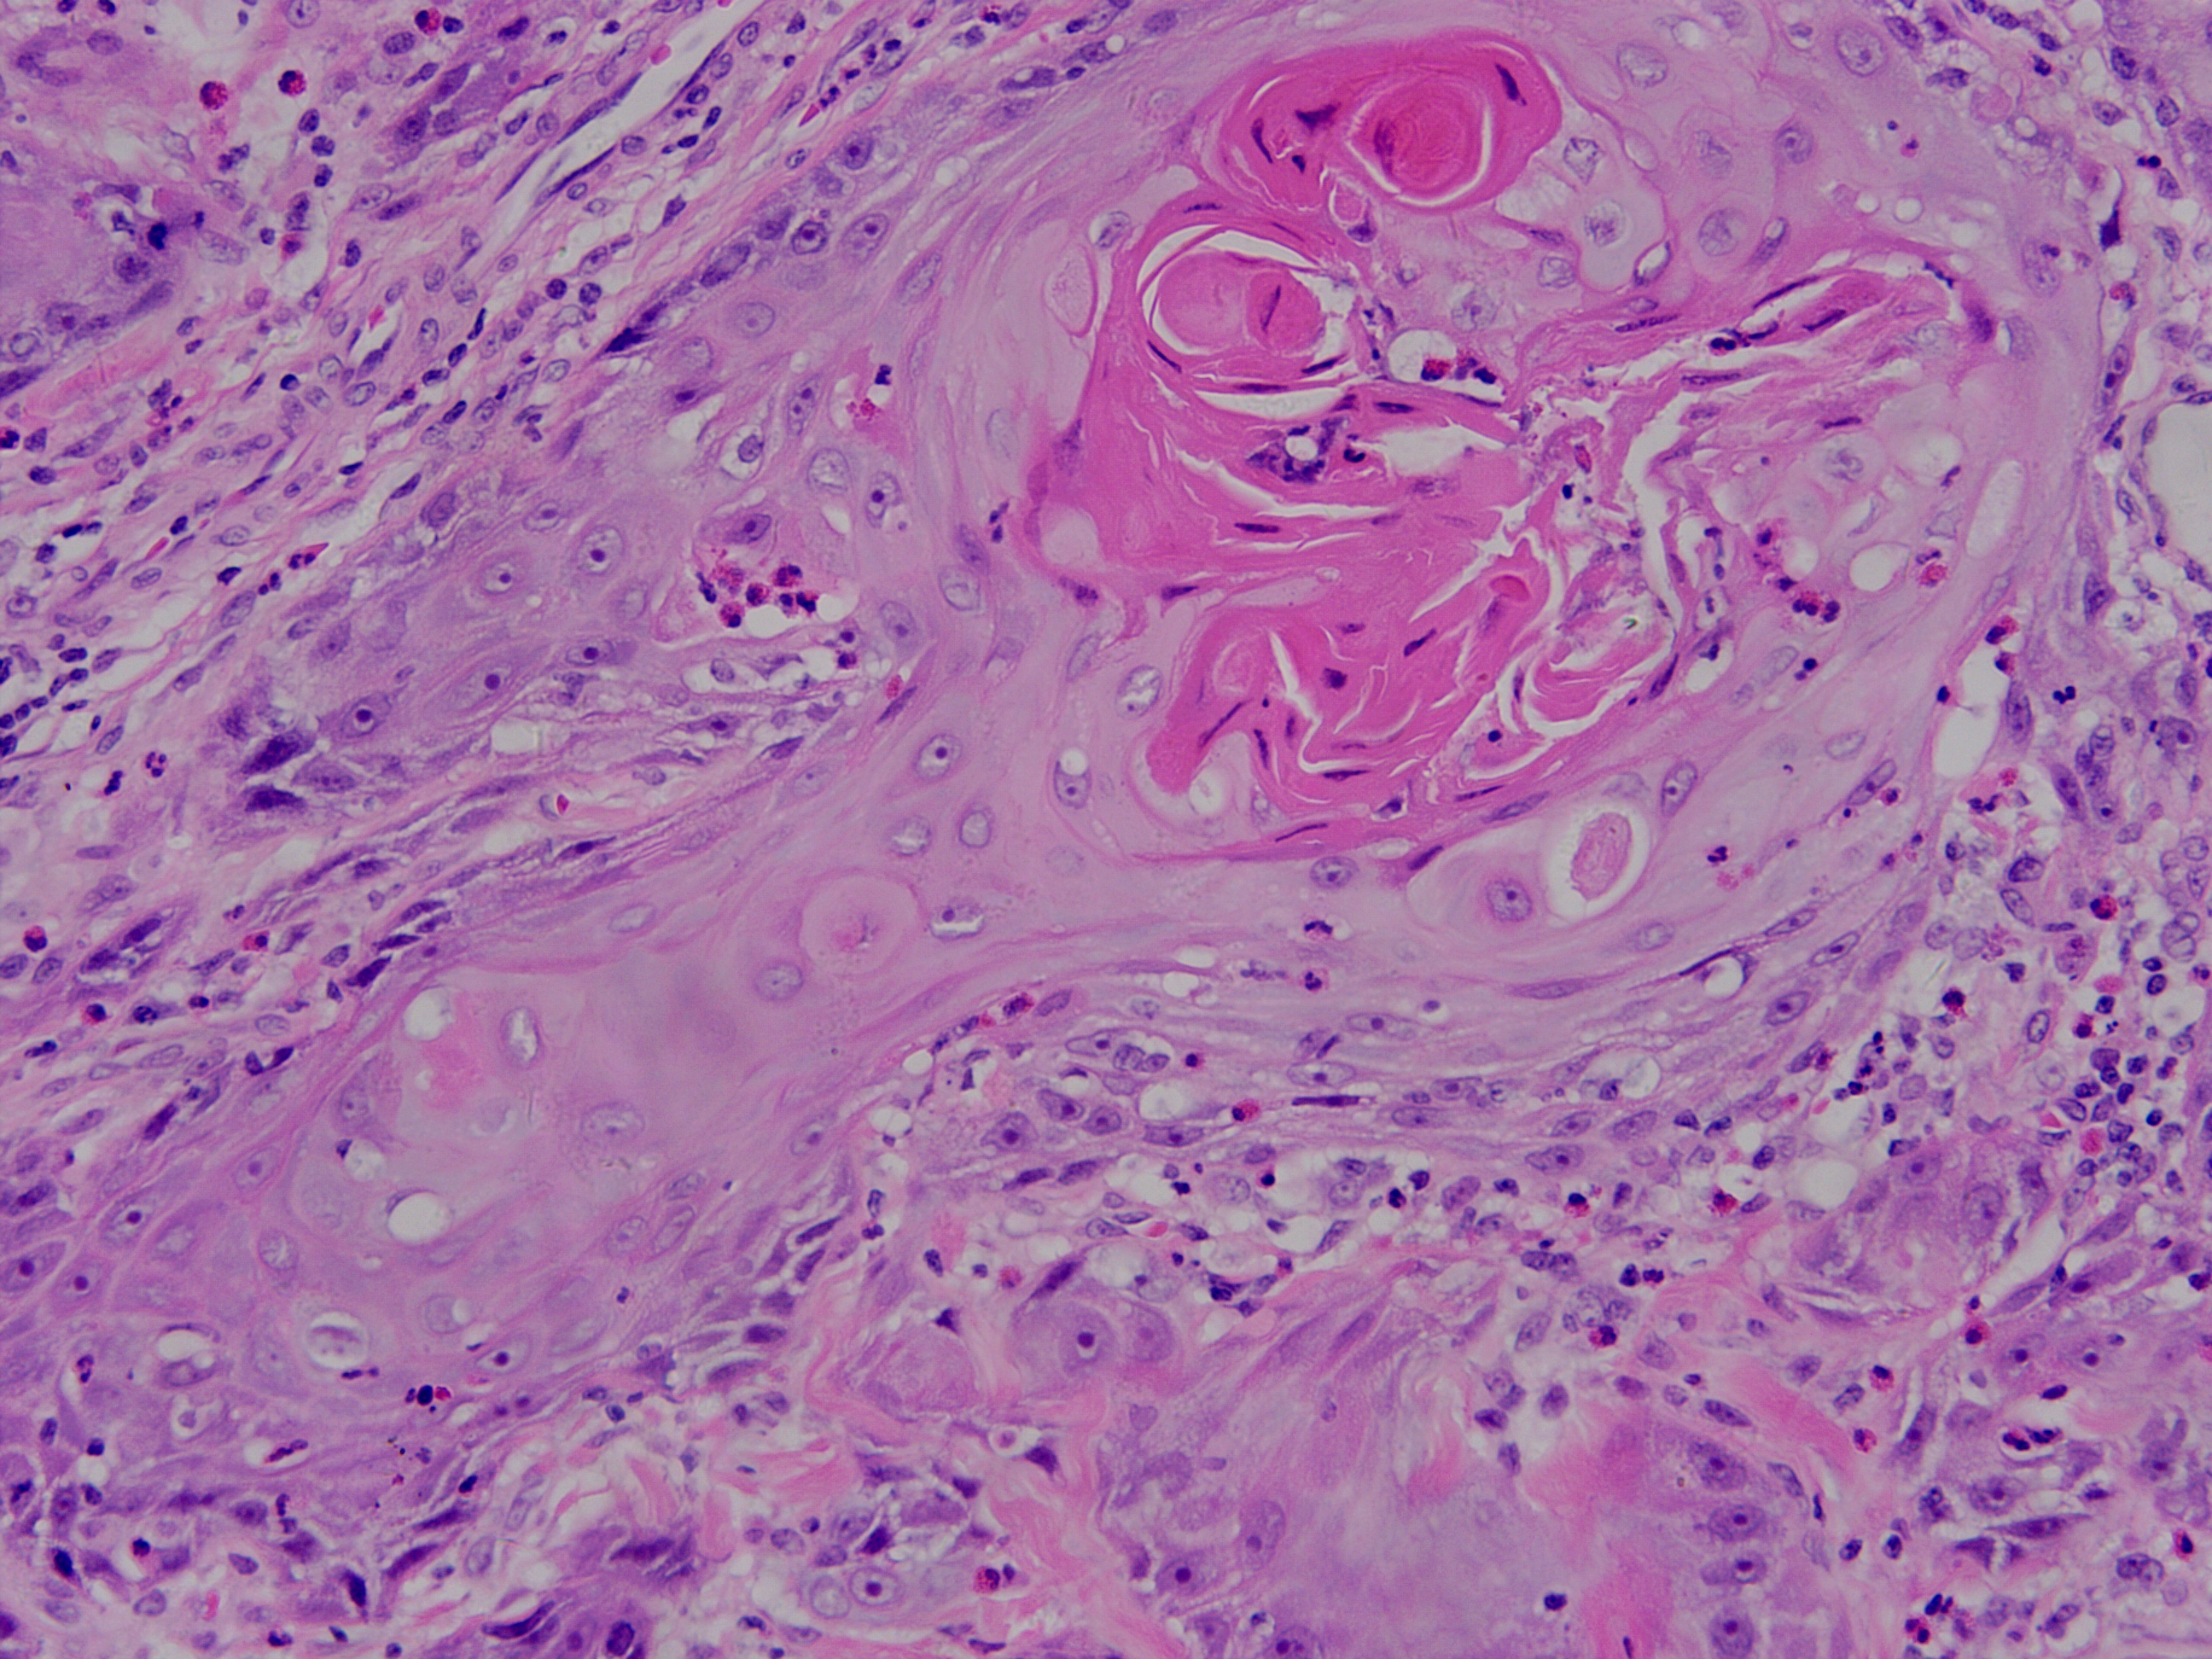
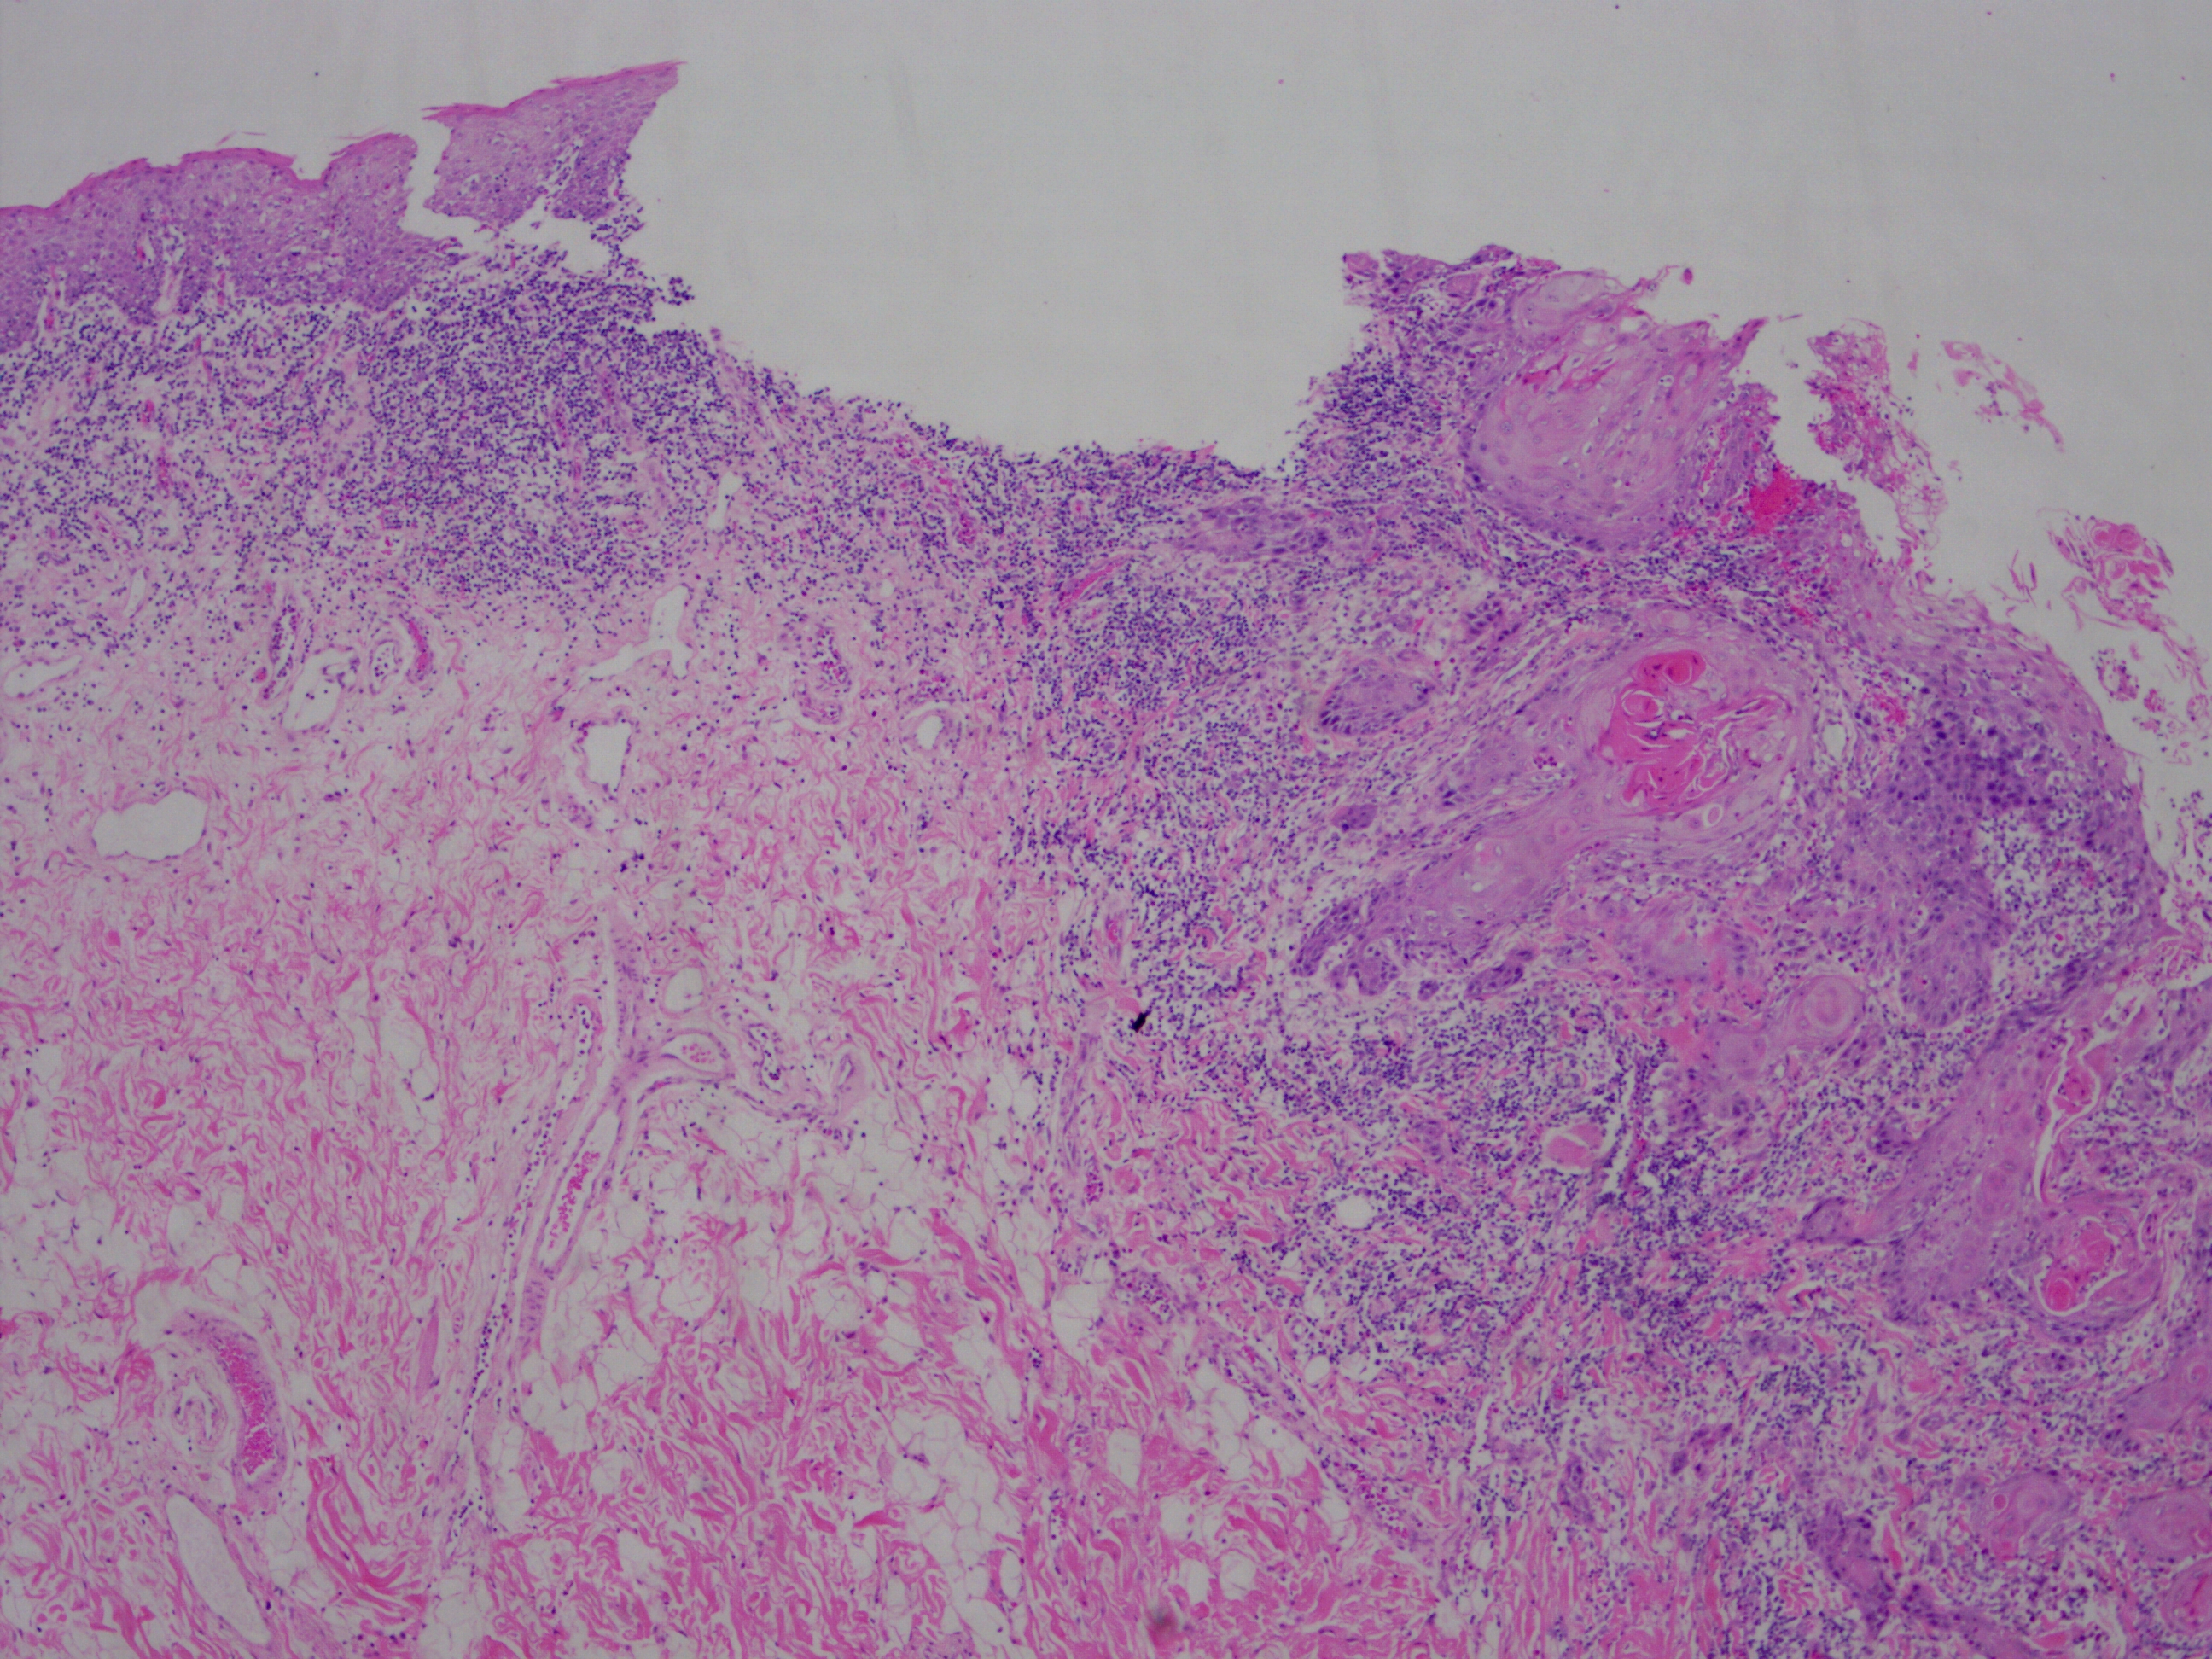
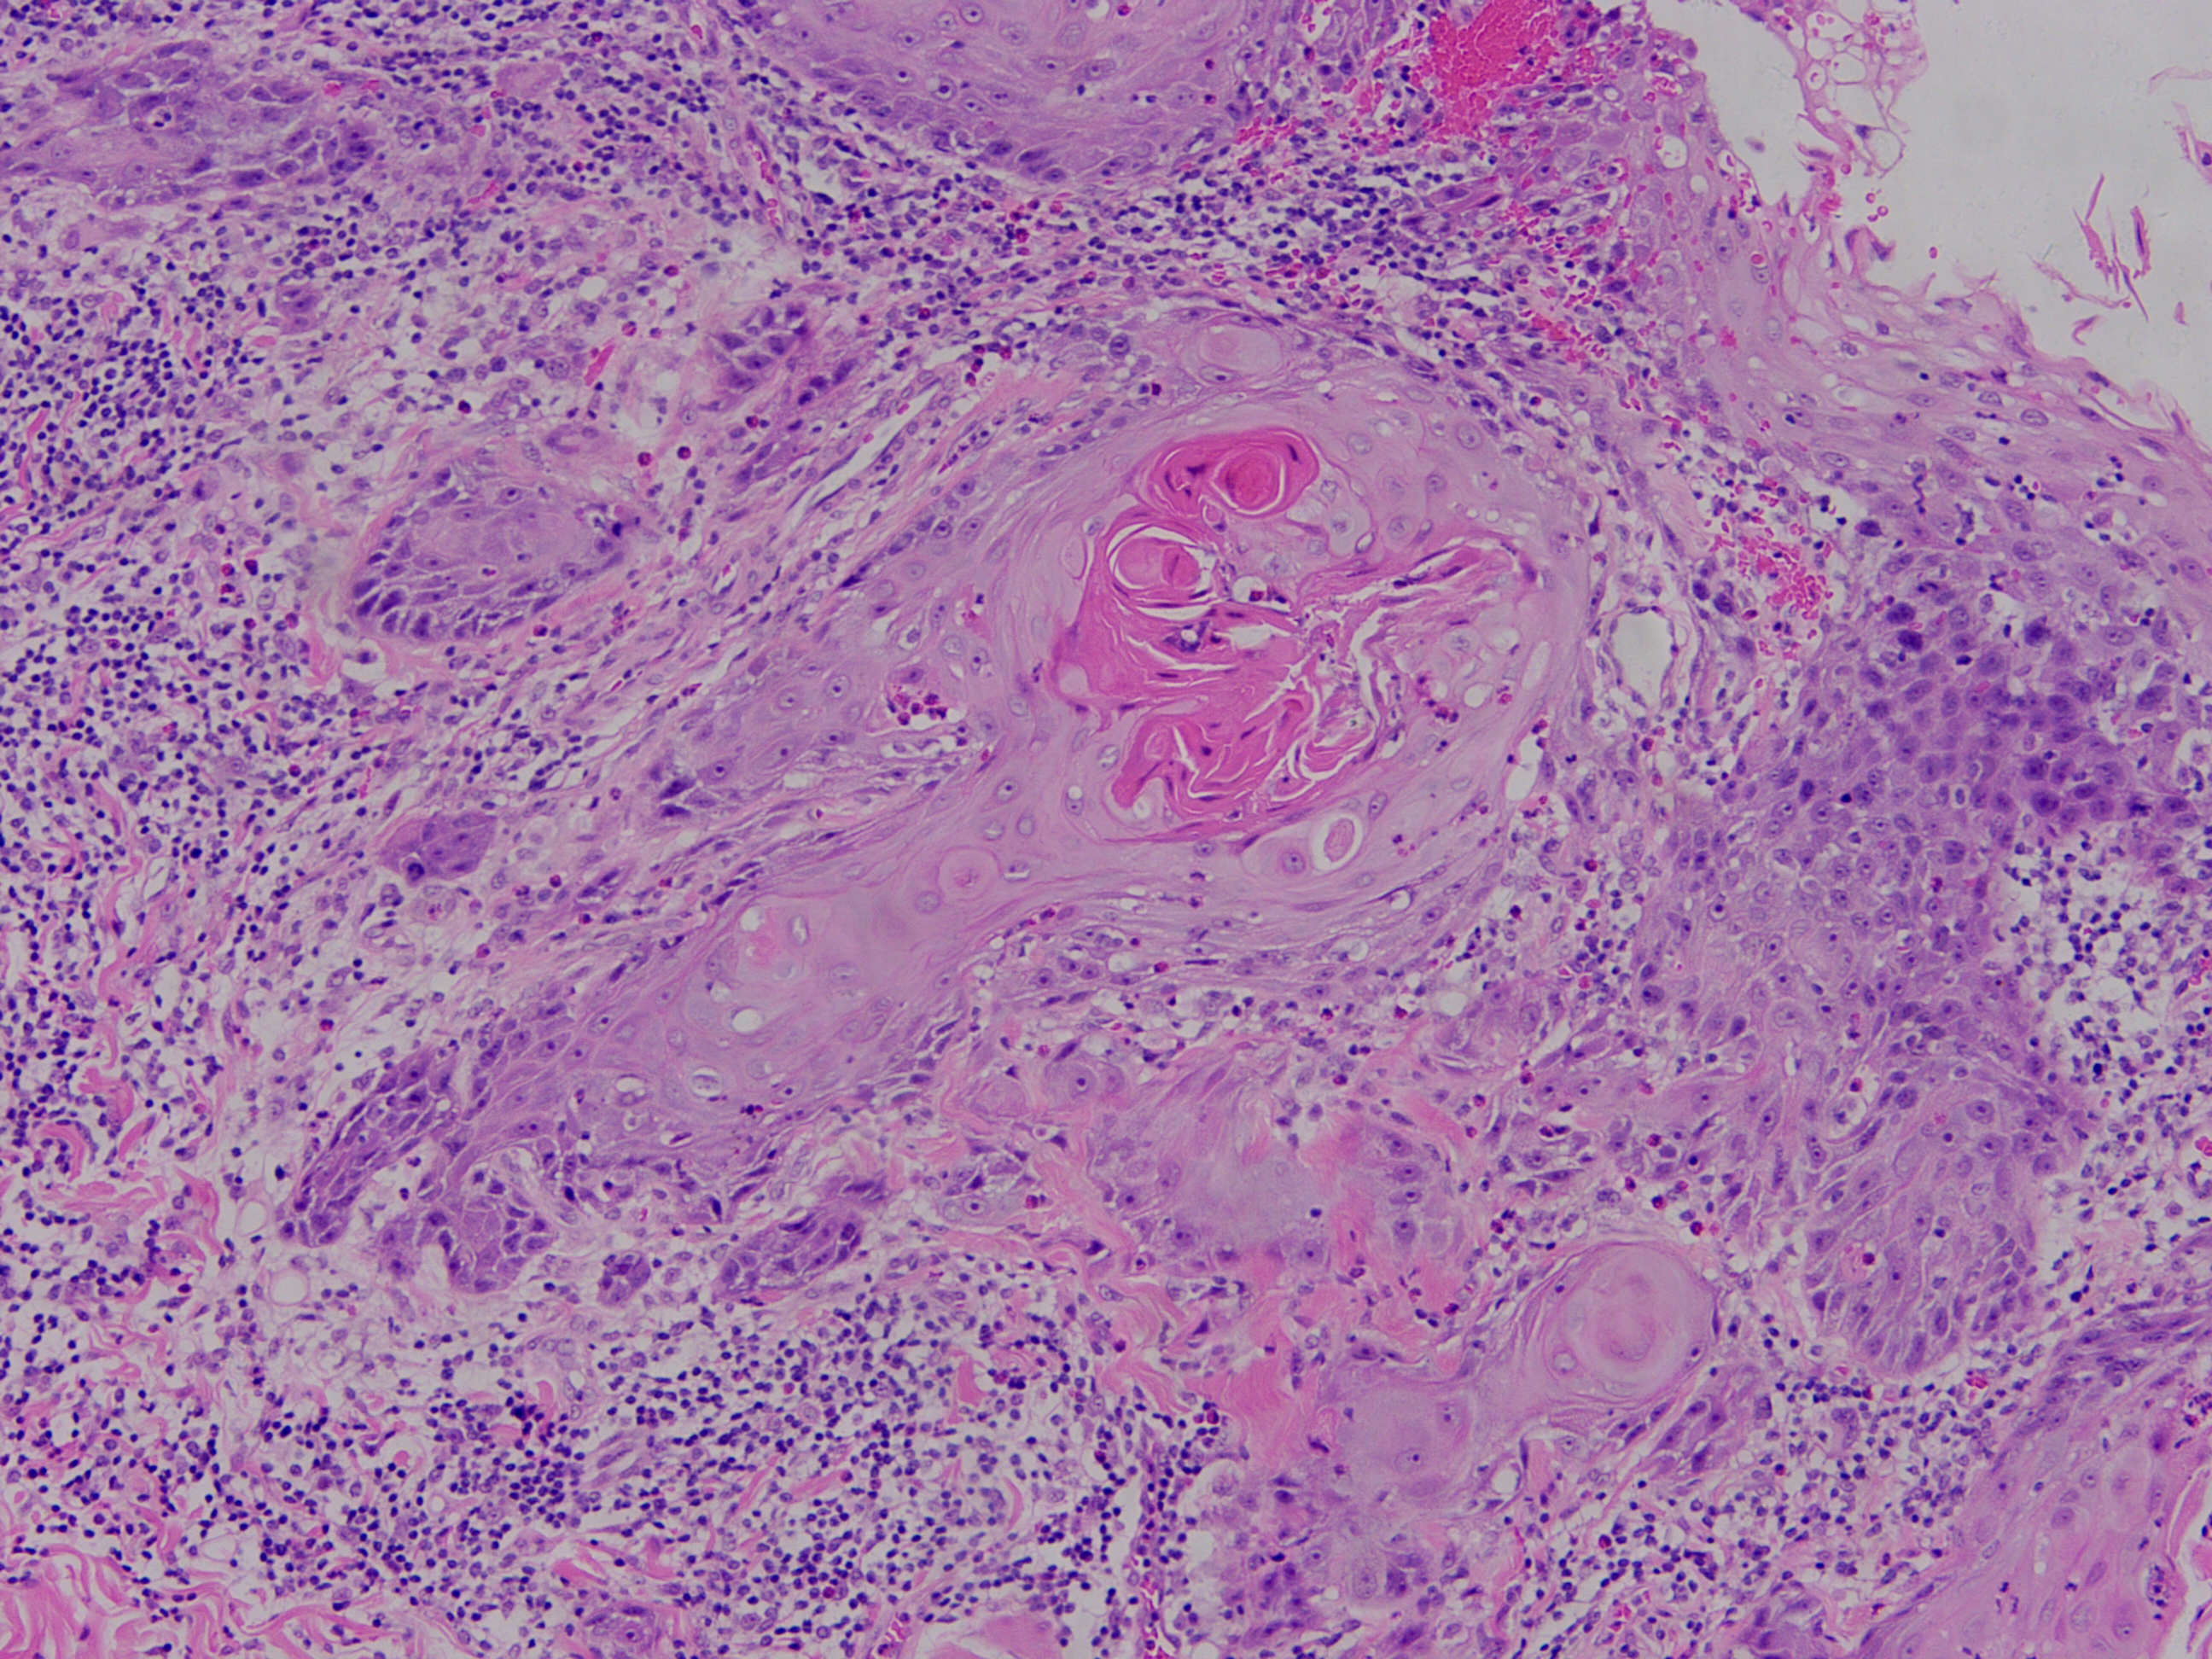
Hematoxylin and eosin section from the inner cheek, with the tumor photographed through the microscope at total magnifications of 200×, 40× and 100×, in that order.
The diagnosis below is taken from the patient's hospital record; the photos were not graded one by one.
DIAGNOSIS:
Moderately differentiated squamous cell carcinoma (G2).